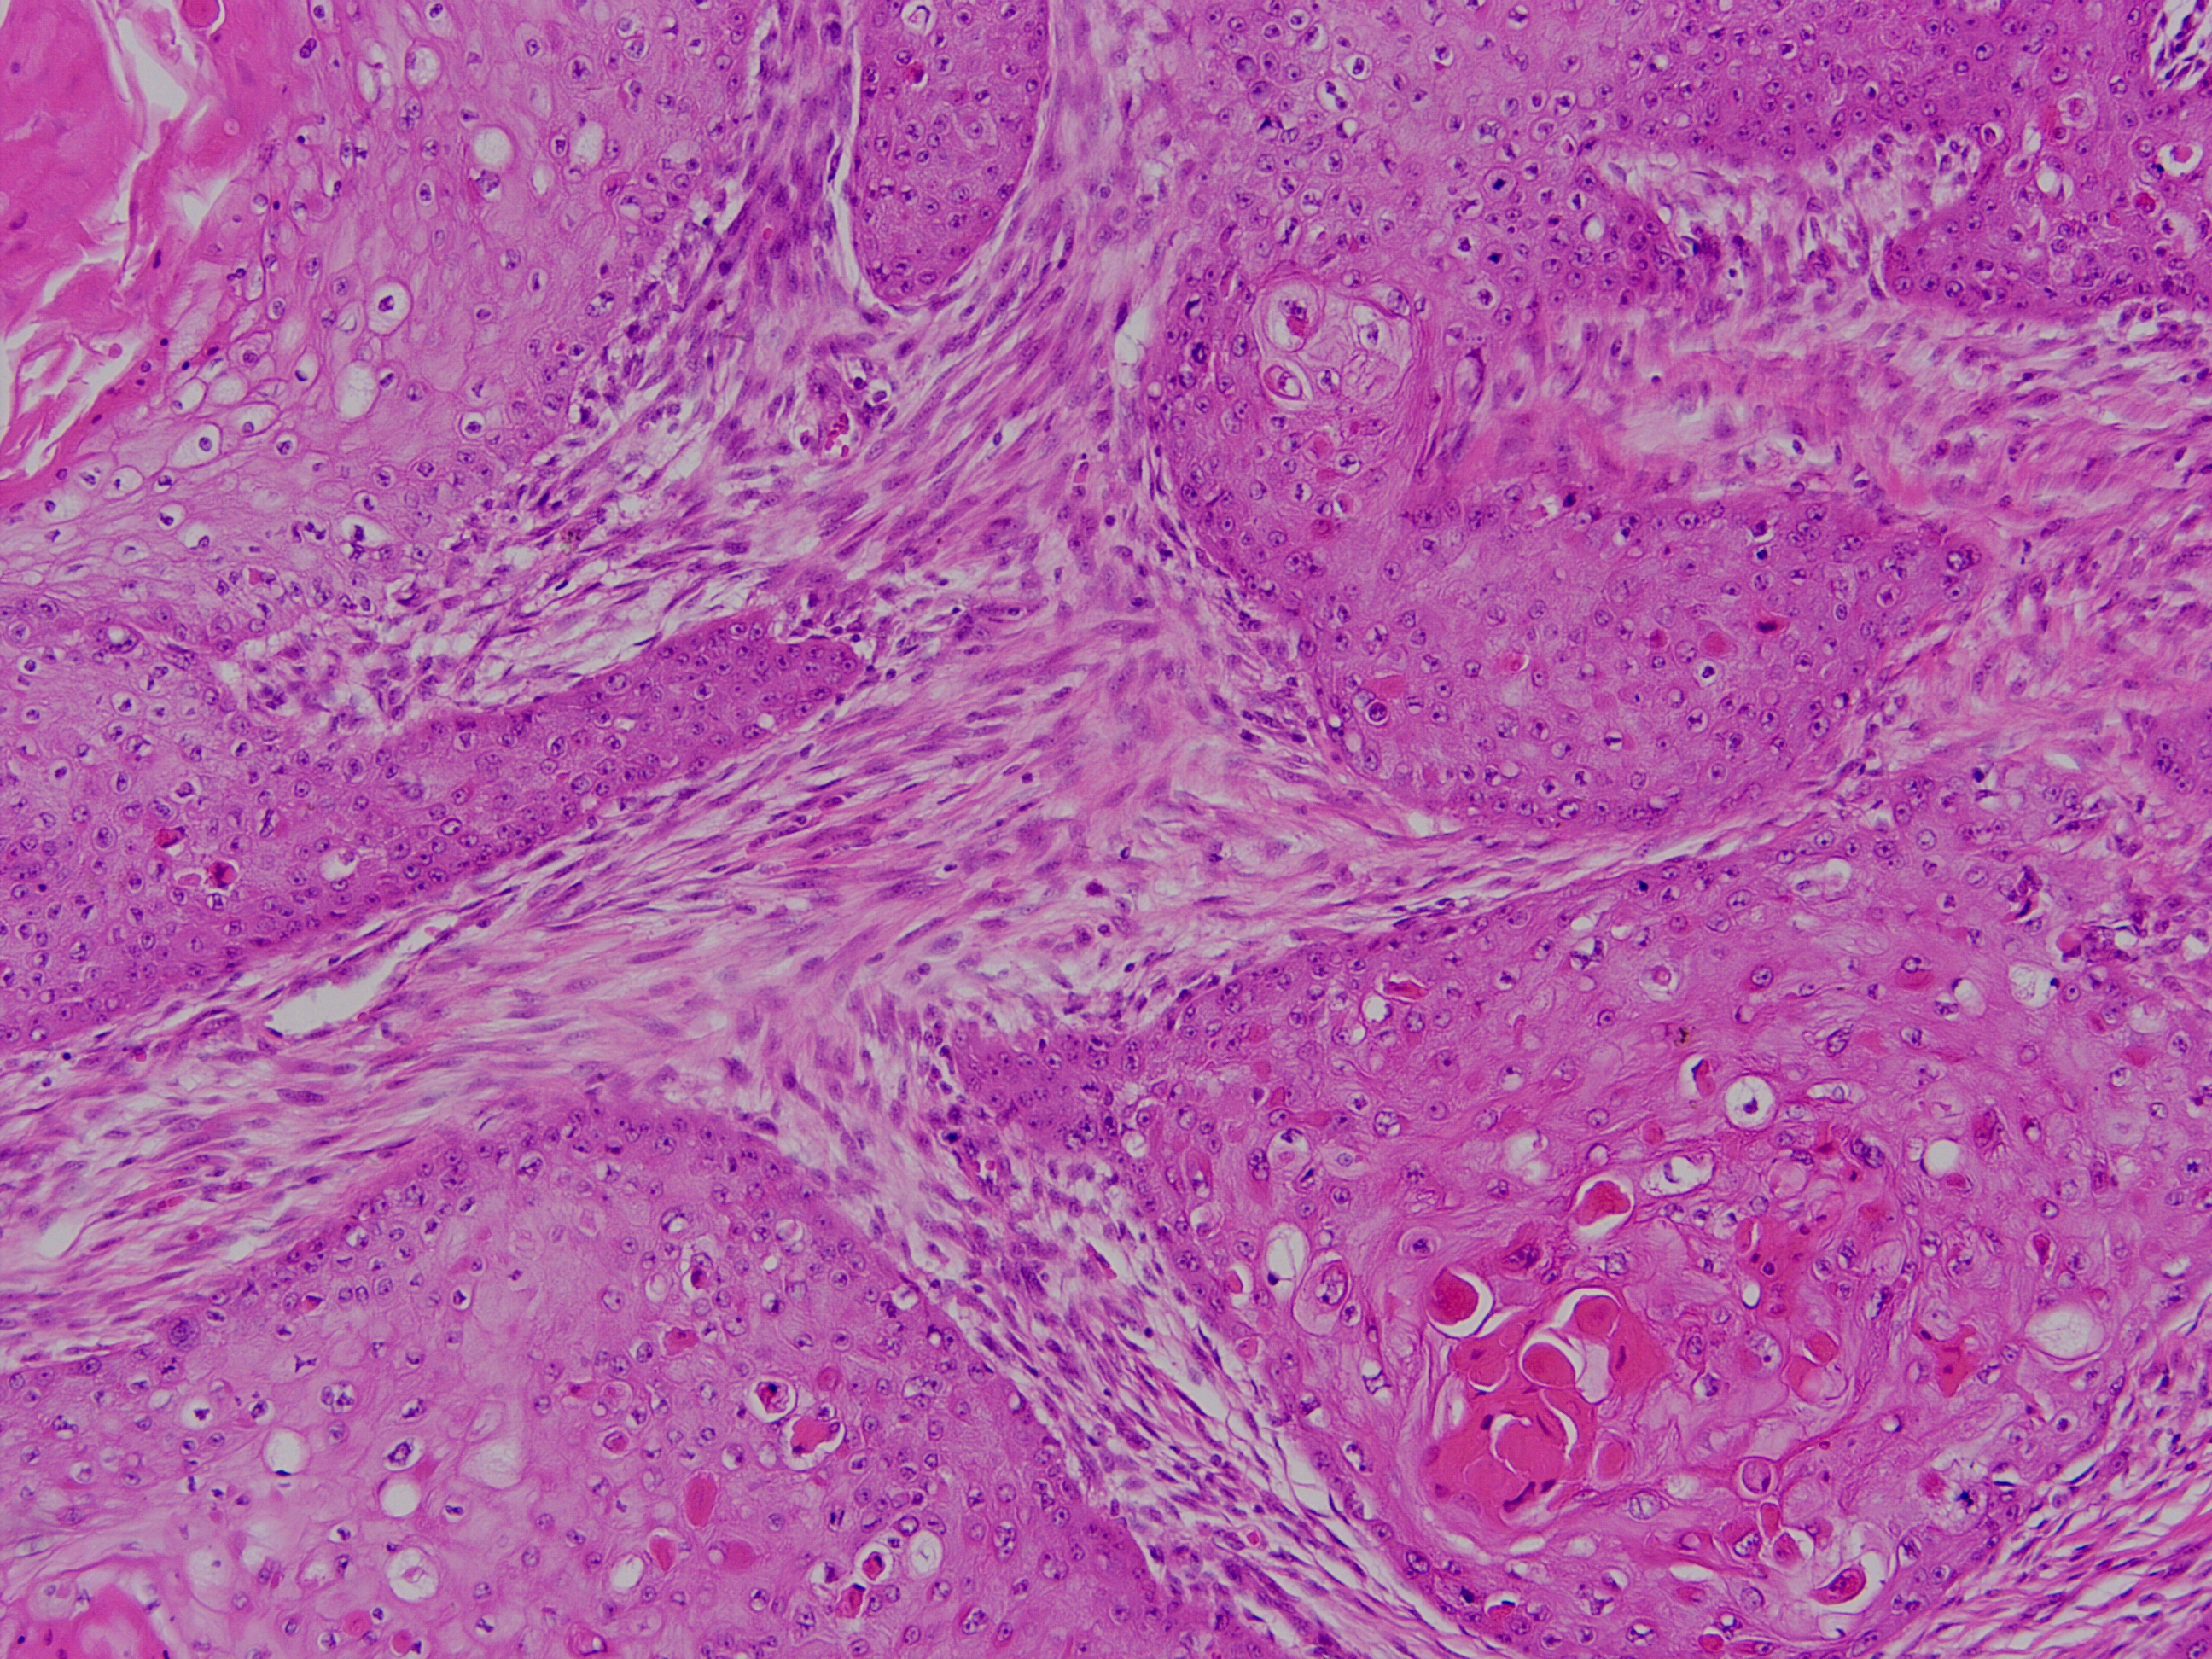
View 1: original magnification x100.
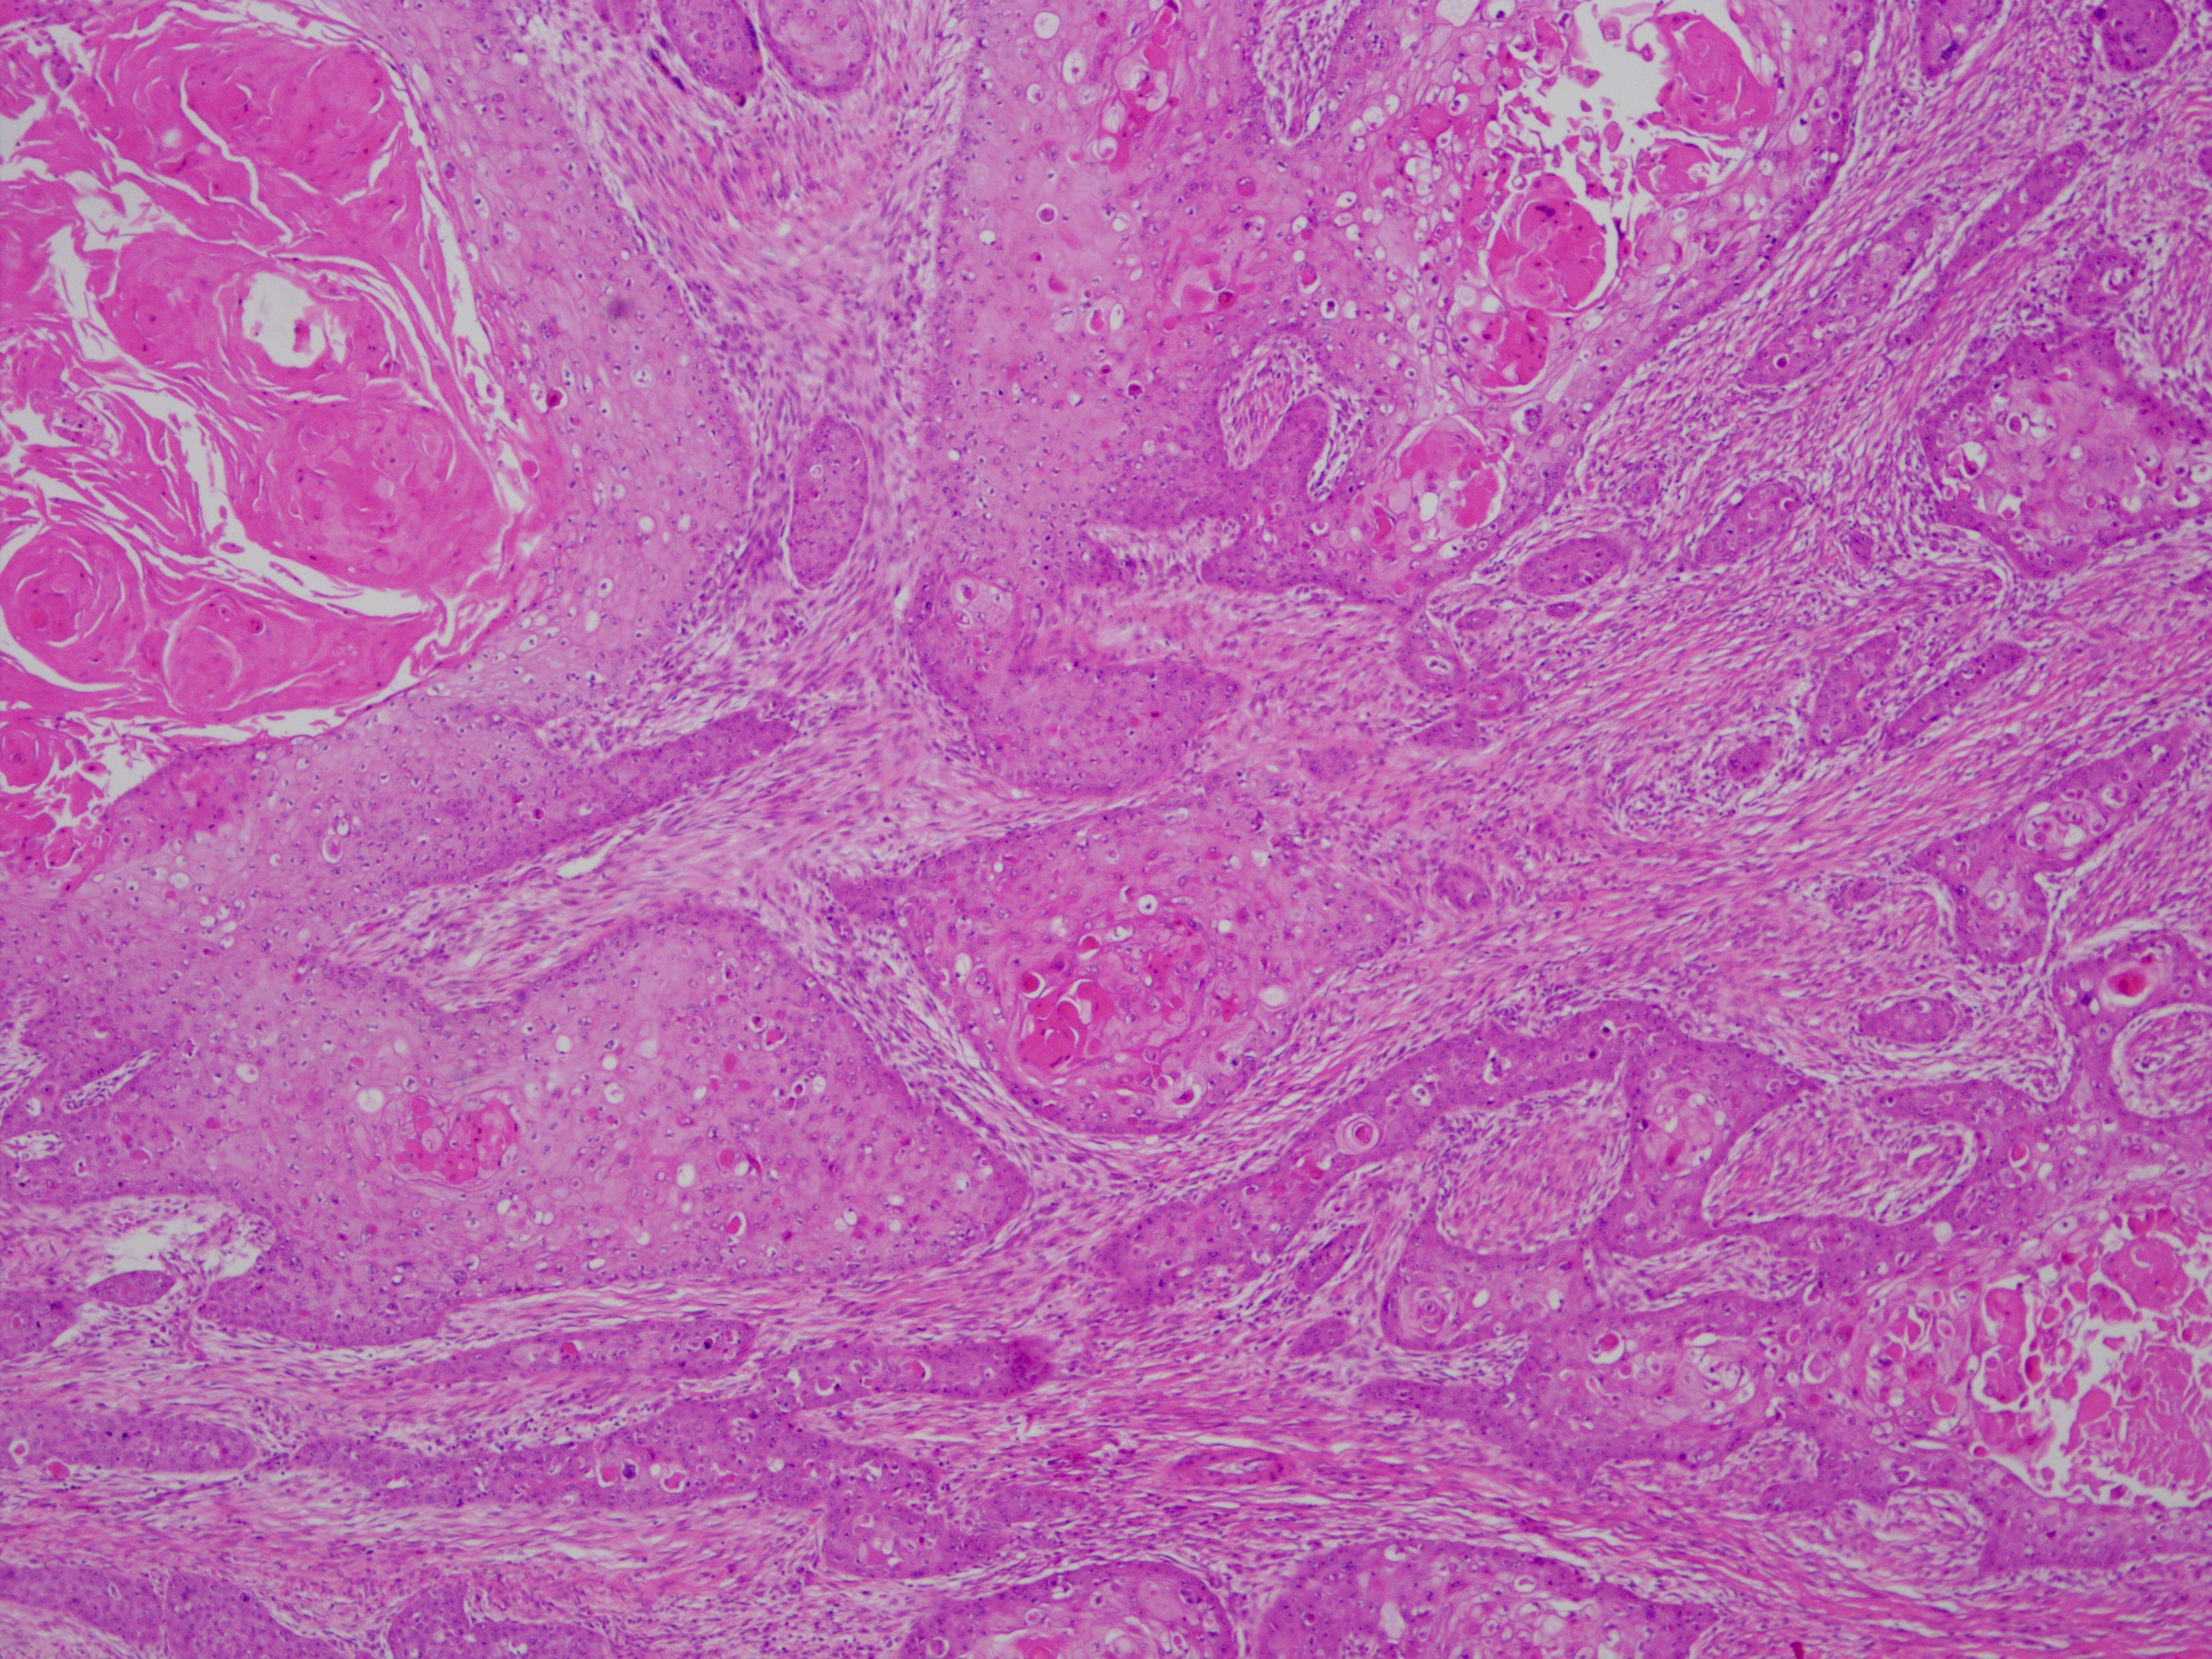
View 2: original magnification x40.
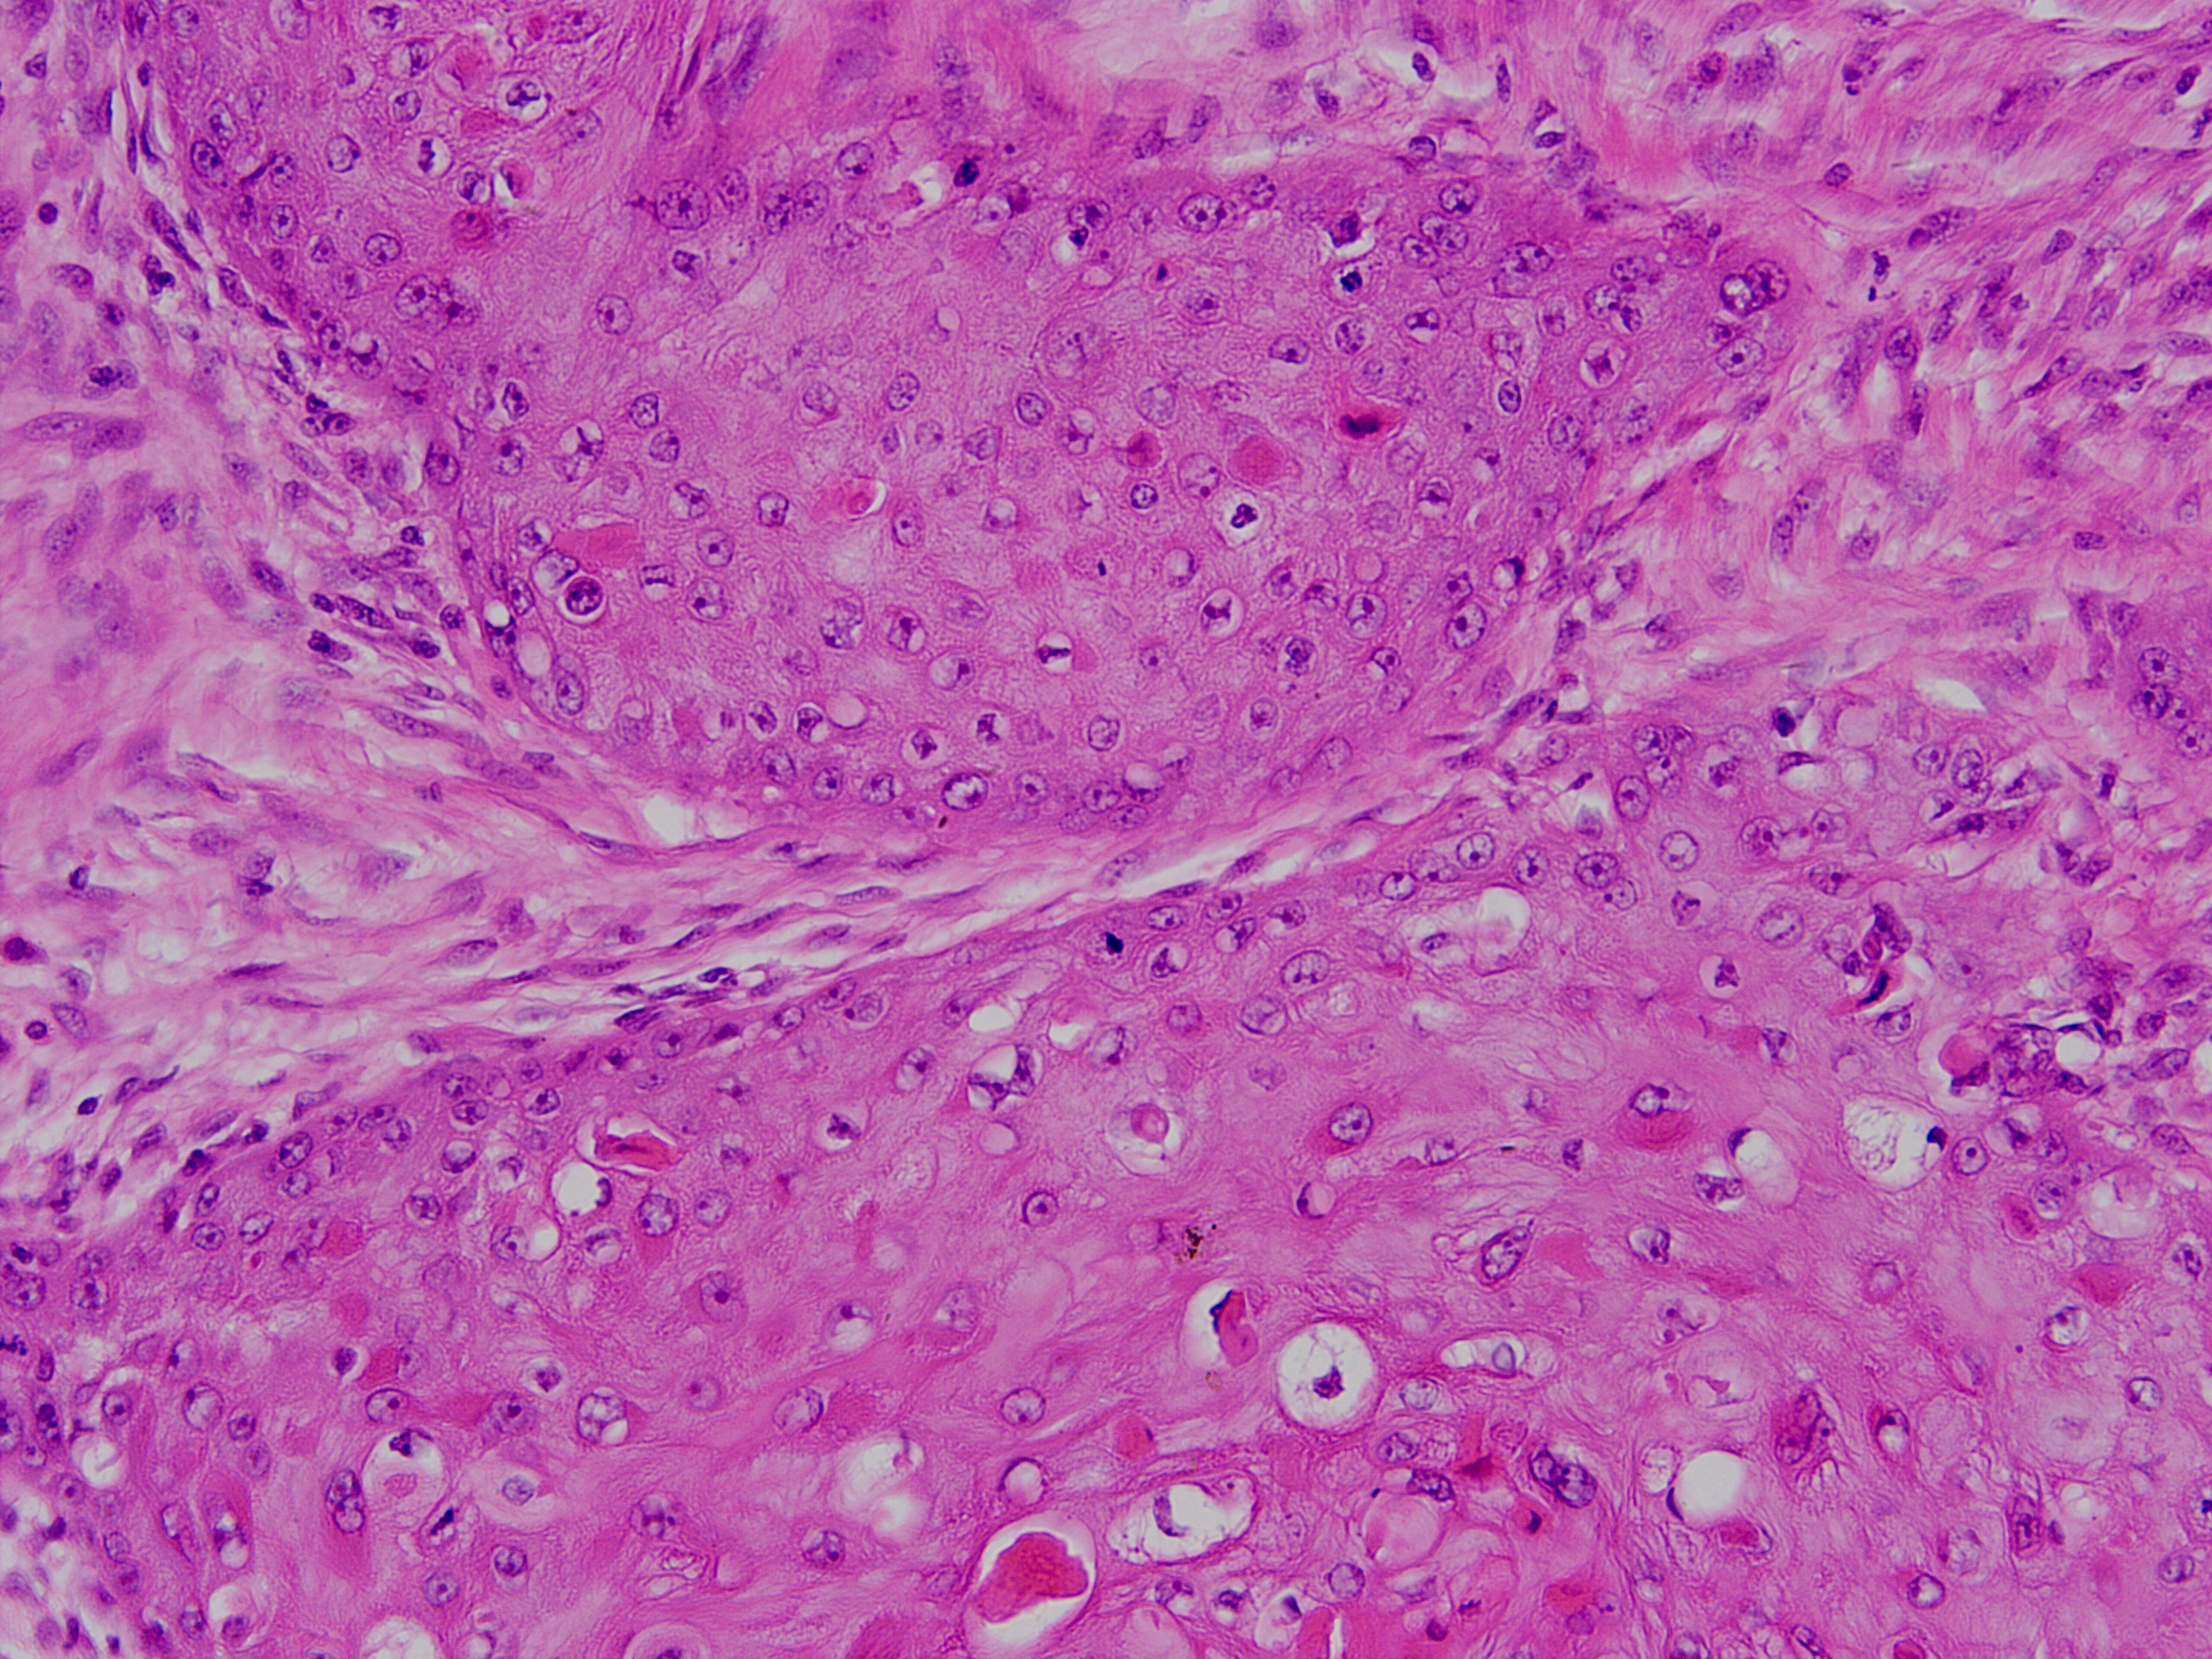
View 3: original magnification x200.
Paraffin section from the gingiva or jaw, H&E: three views of one area from the tumor core.
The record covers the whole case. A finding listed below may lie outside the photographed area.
The patient's tumor was reported as well differentiated squamous cell carcinoma (G1). Recorded findings include perineural invasion (PNI). No evidence of vascular invasion or lymph node metastasis is recorded. The record gives the resection margin as clear of tumor.